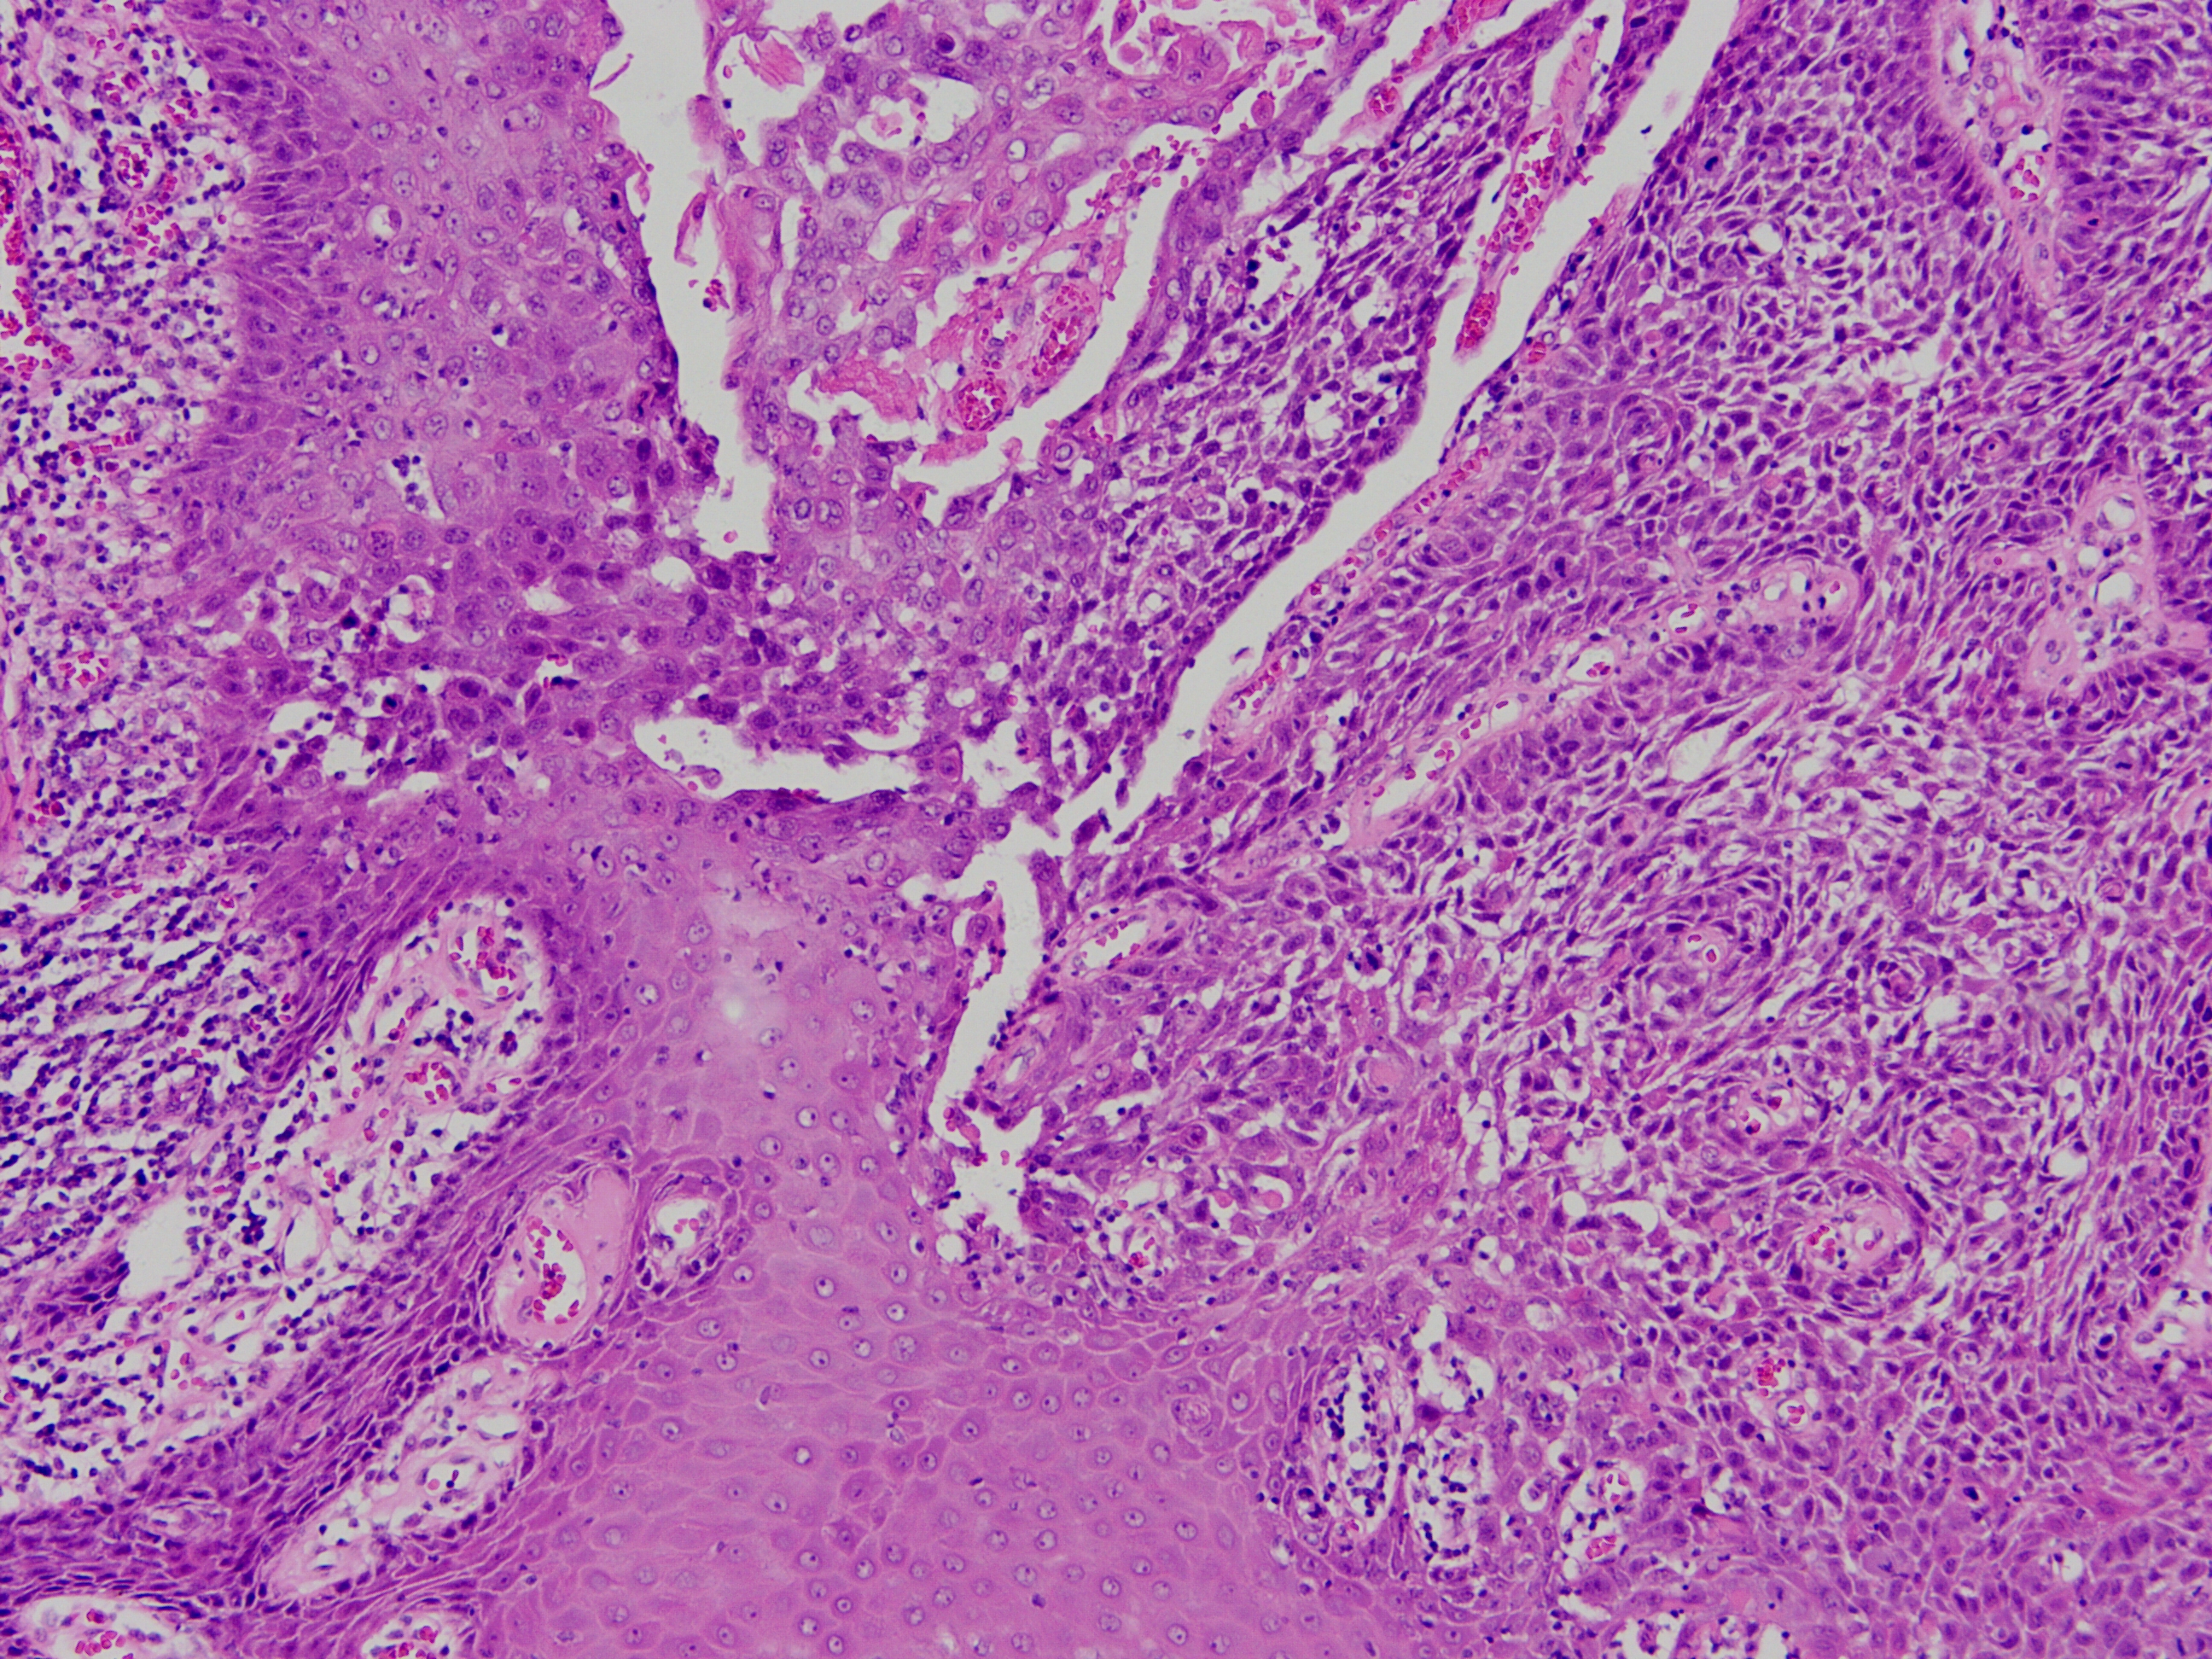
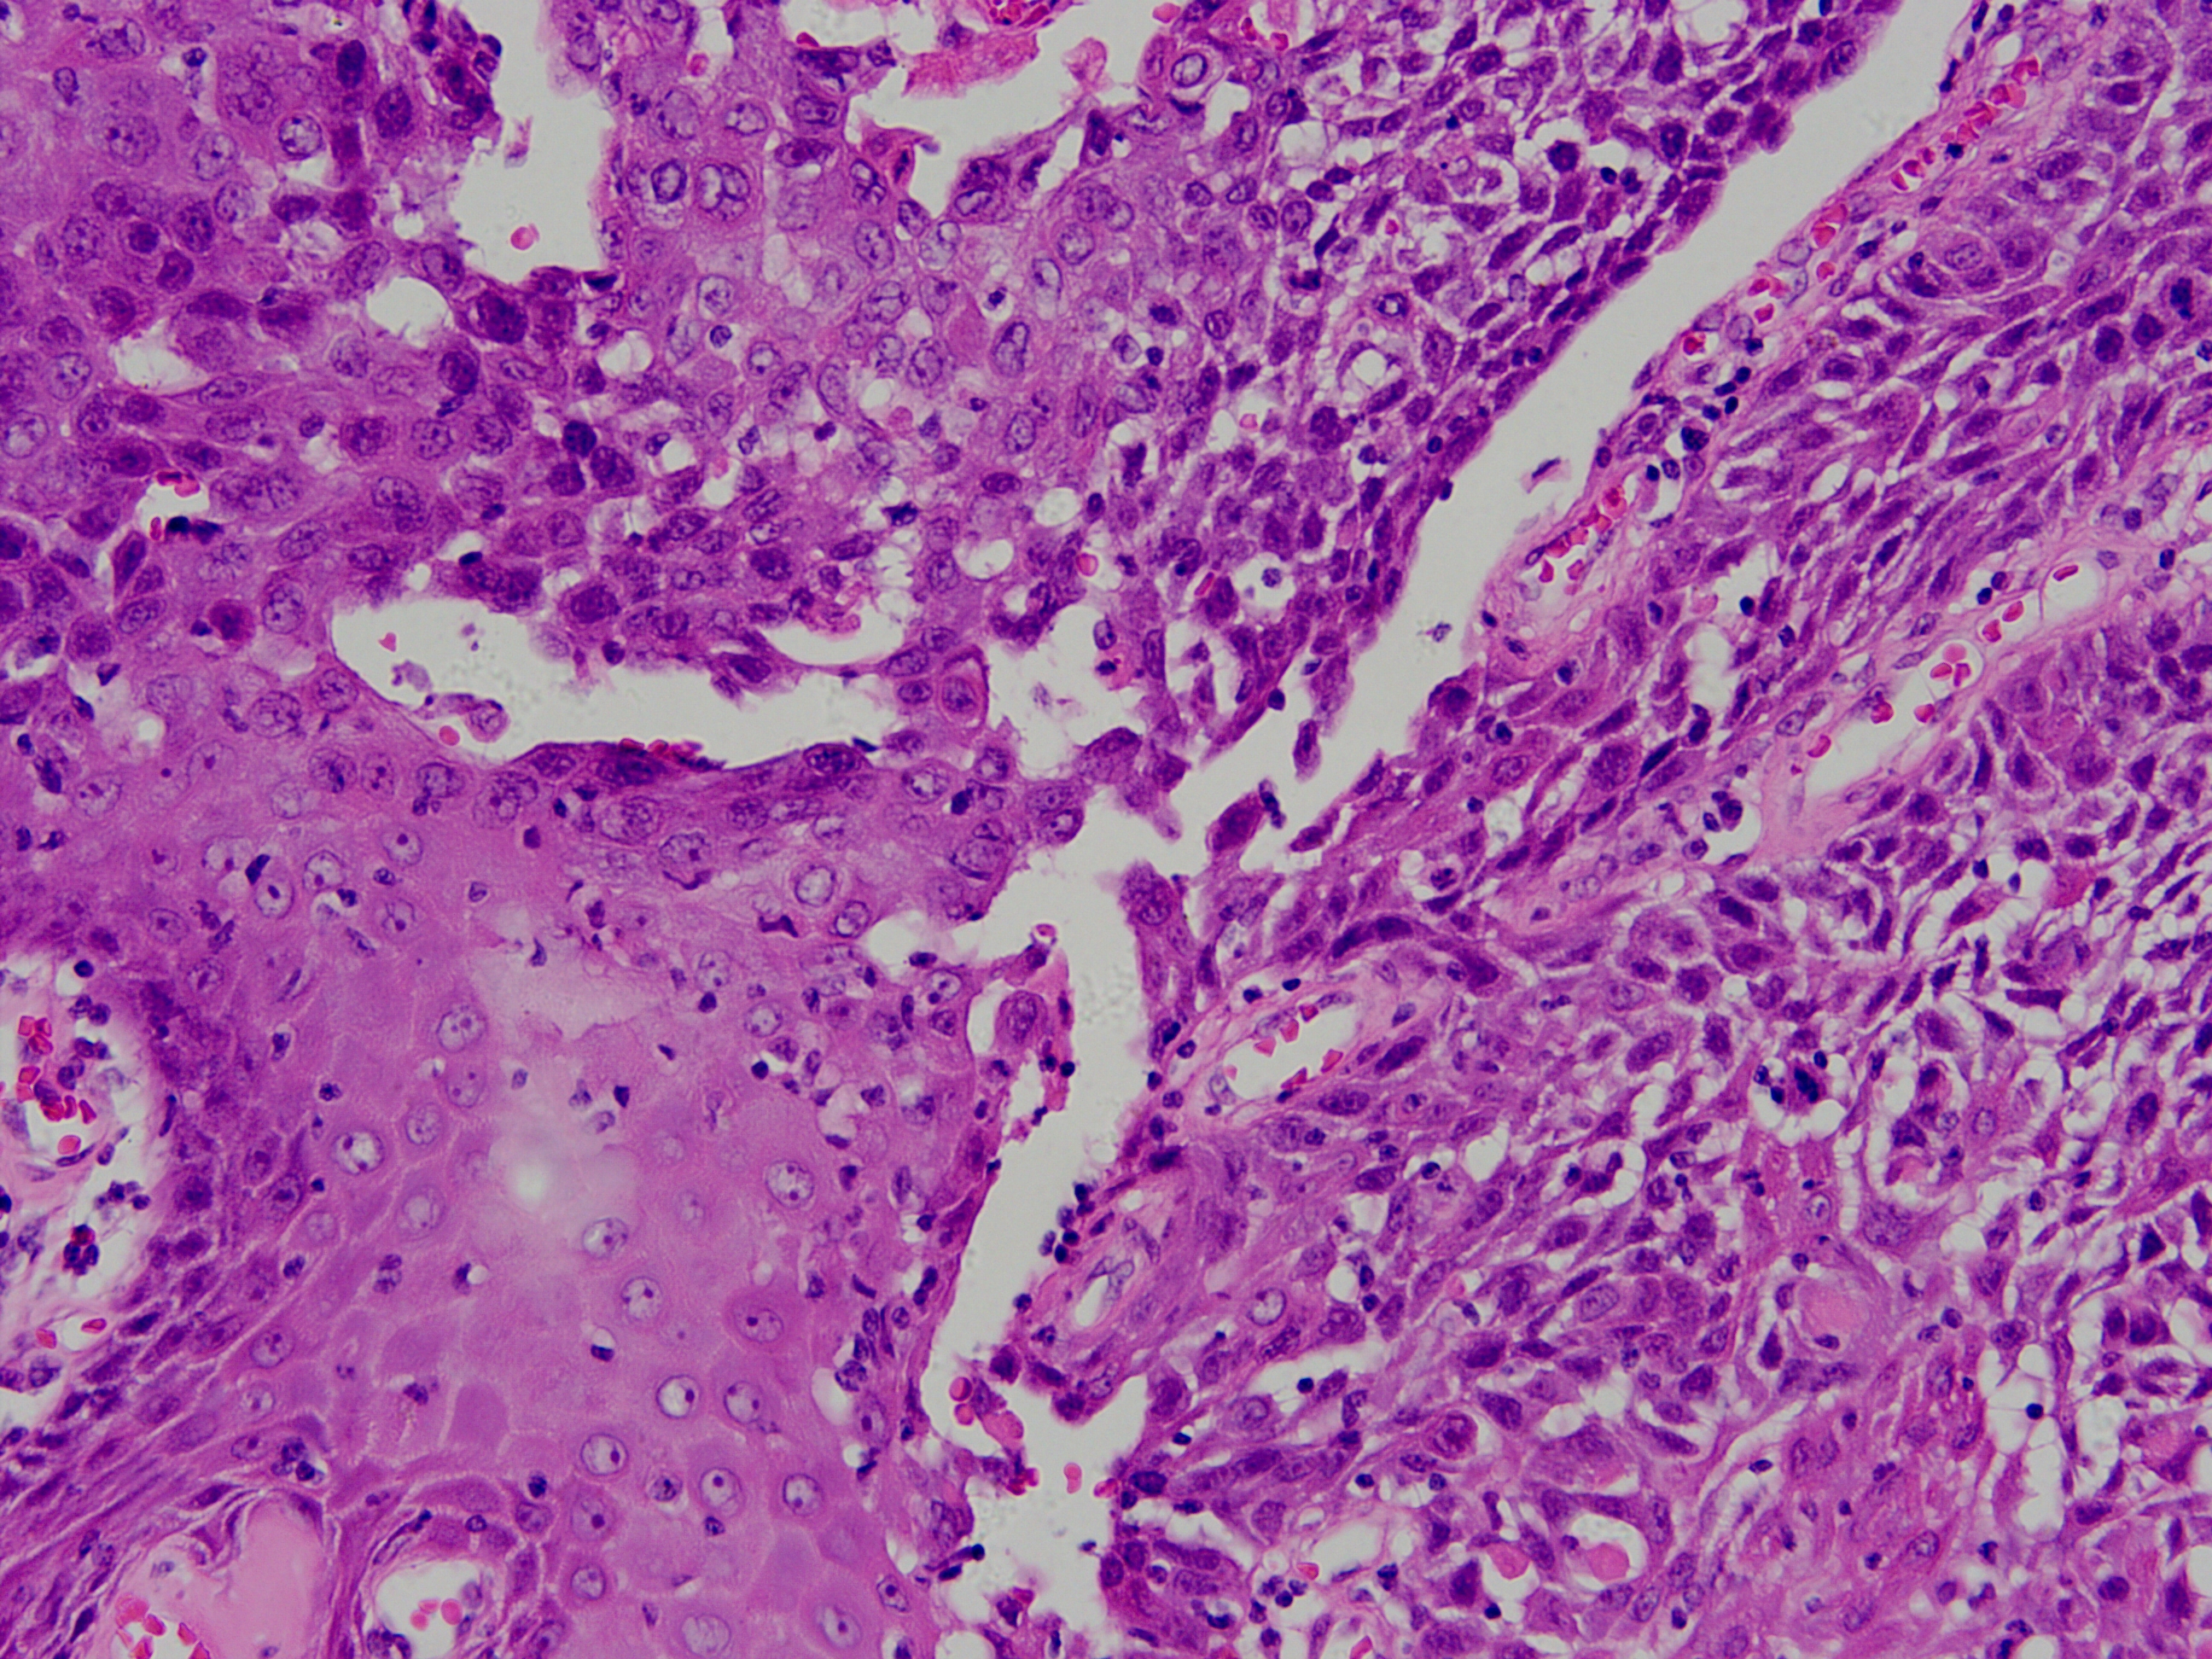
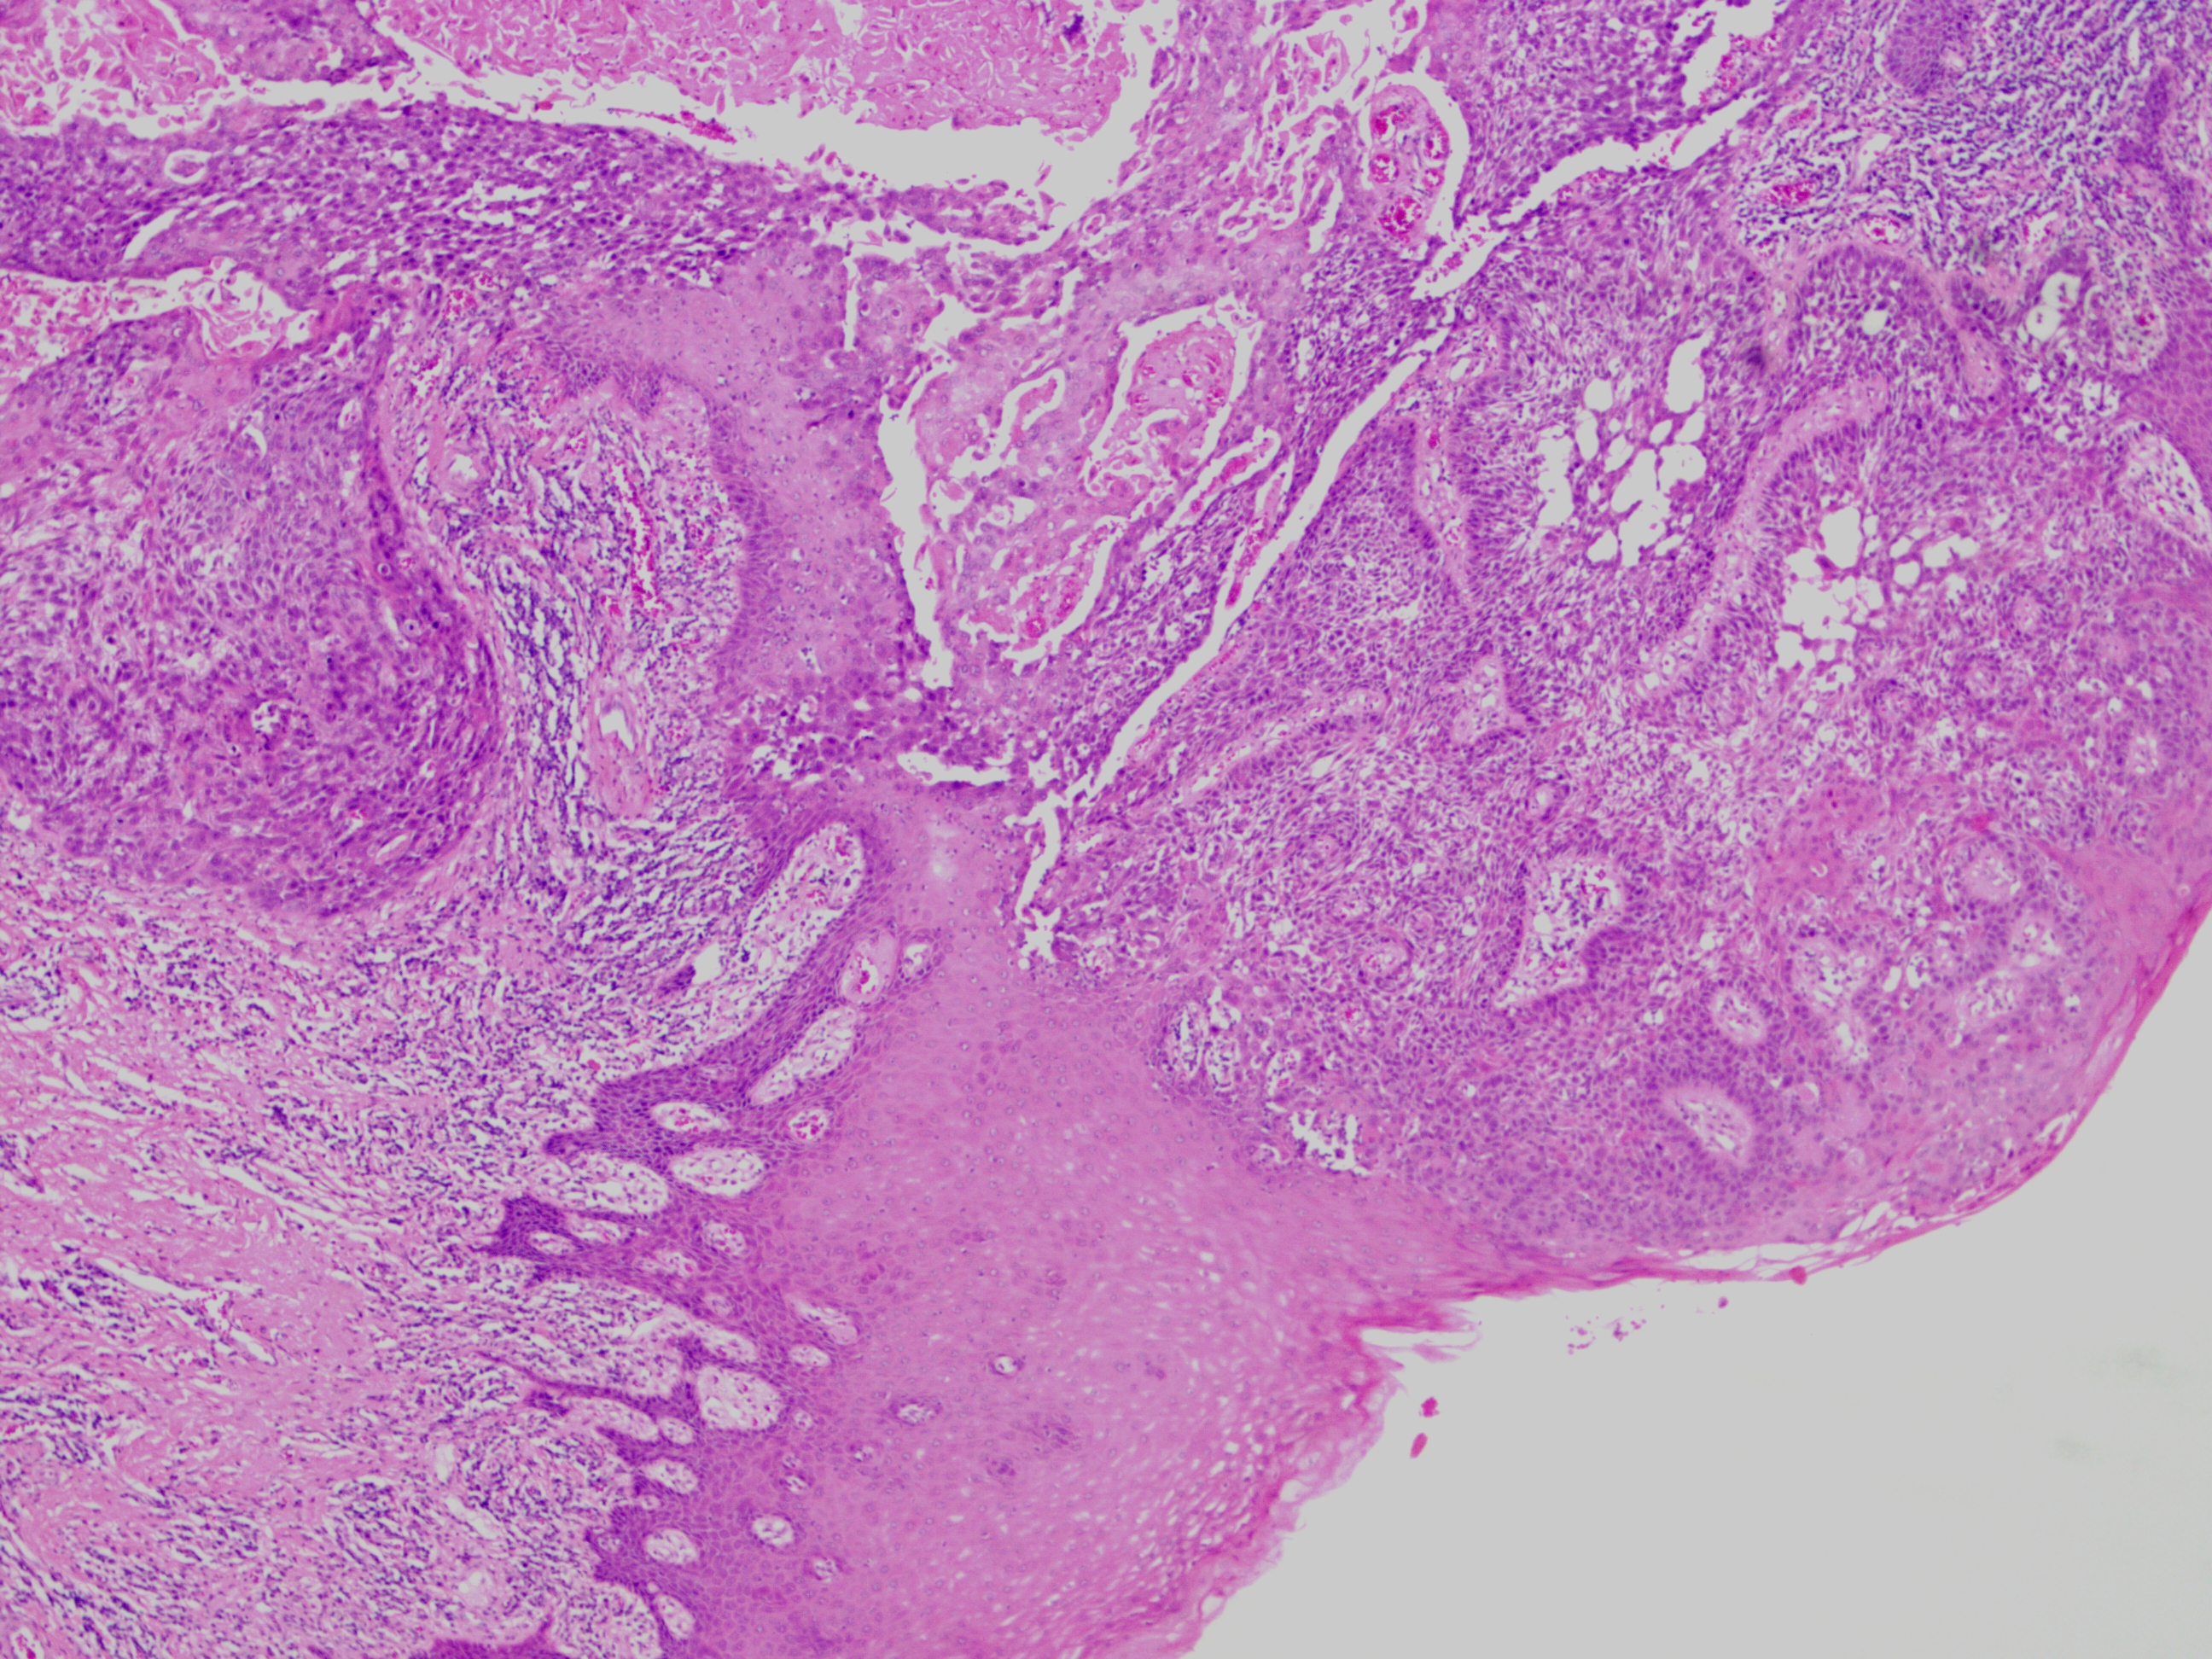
Light microscopy, hematoxylin and eosin stain, tissue from the gingiva or jaw. In view is the tumor at original magnifications of x100, x200 and x40, in that order.
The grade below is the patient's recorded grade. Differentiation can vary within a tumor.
Pathology gave a diagnosis of moderately differentiated squamous cell carcinoma (G2).